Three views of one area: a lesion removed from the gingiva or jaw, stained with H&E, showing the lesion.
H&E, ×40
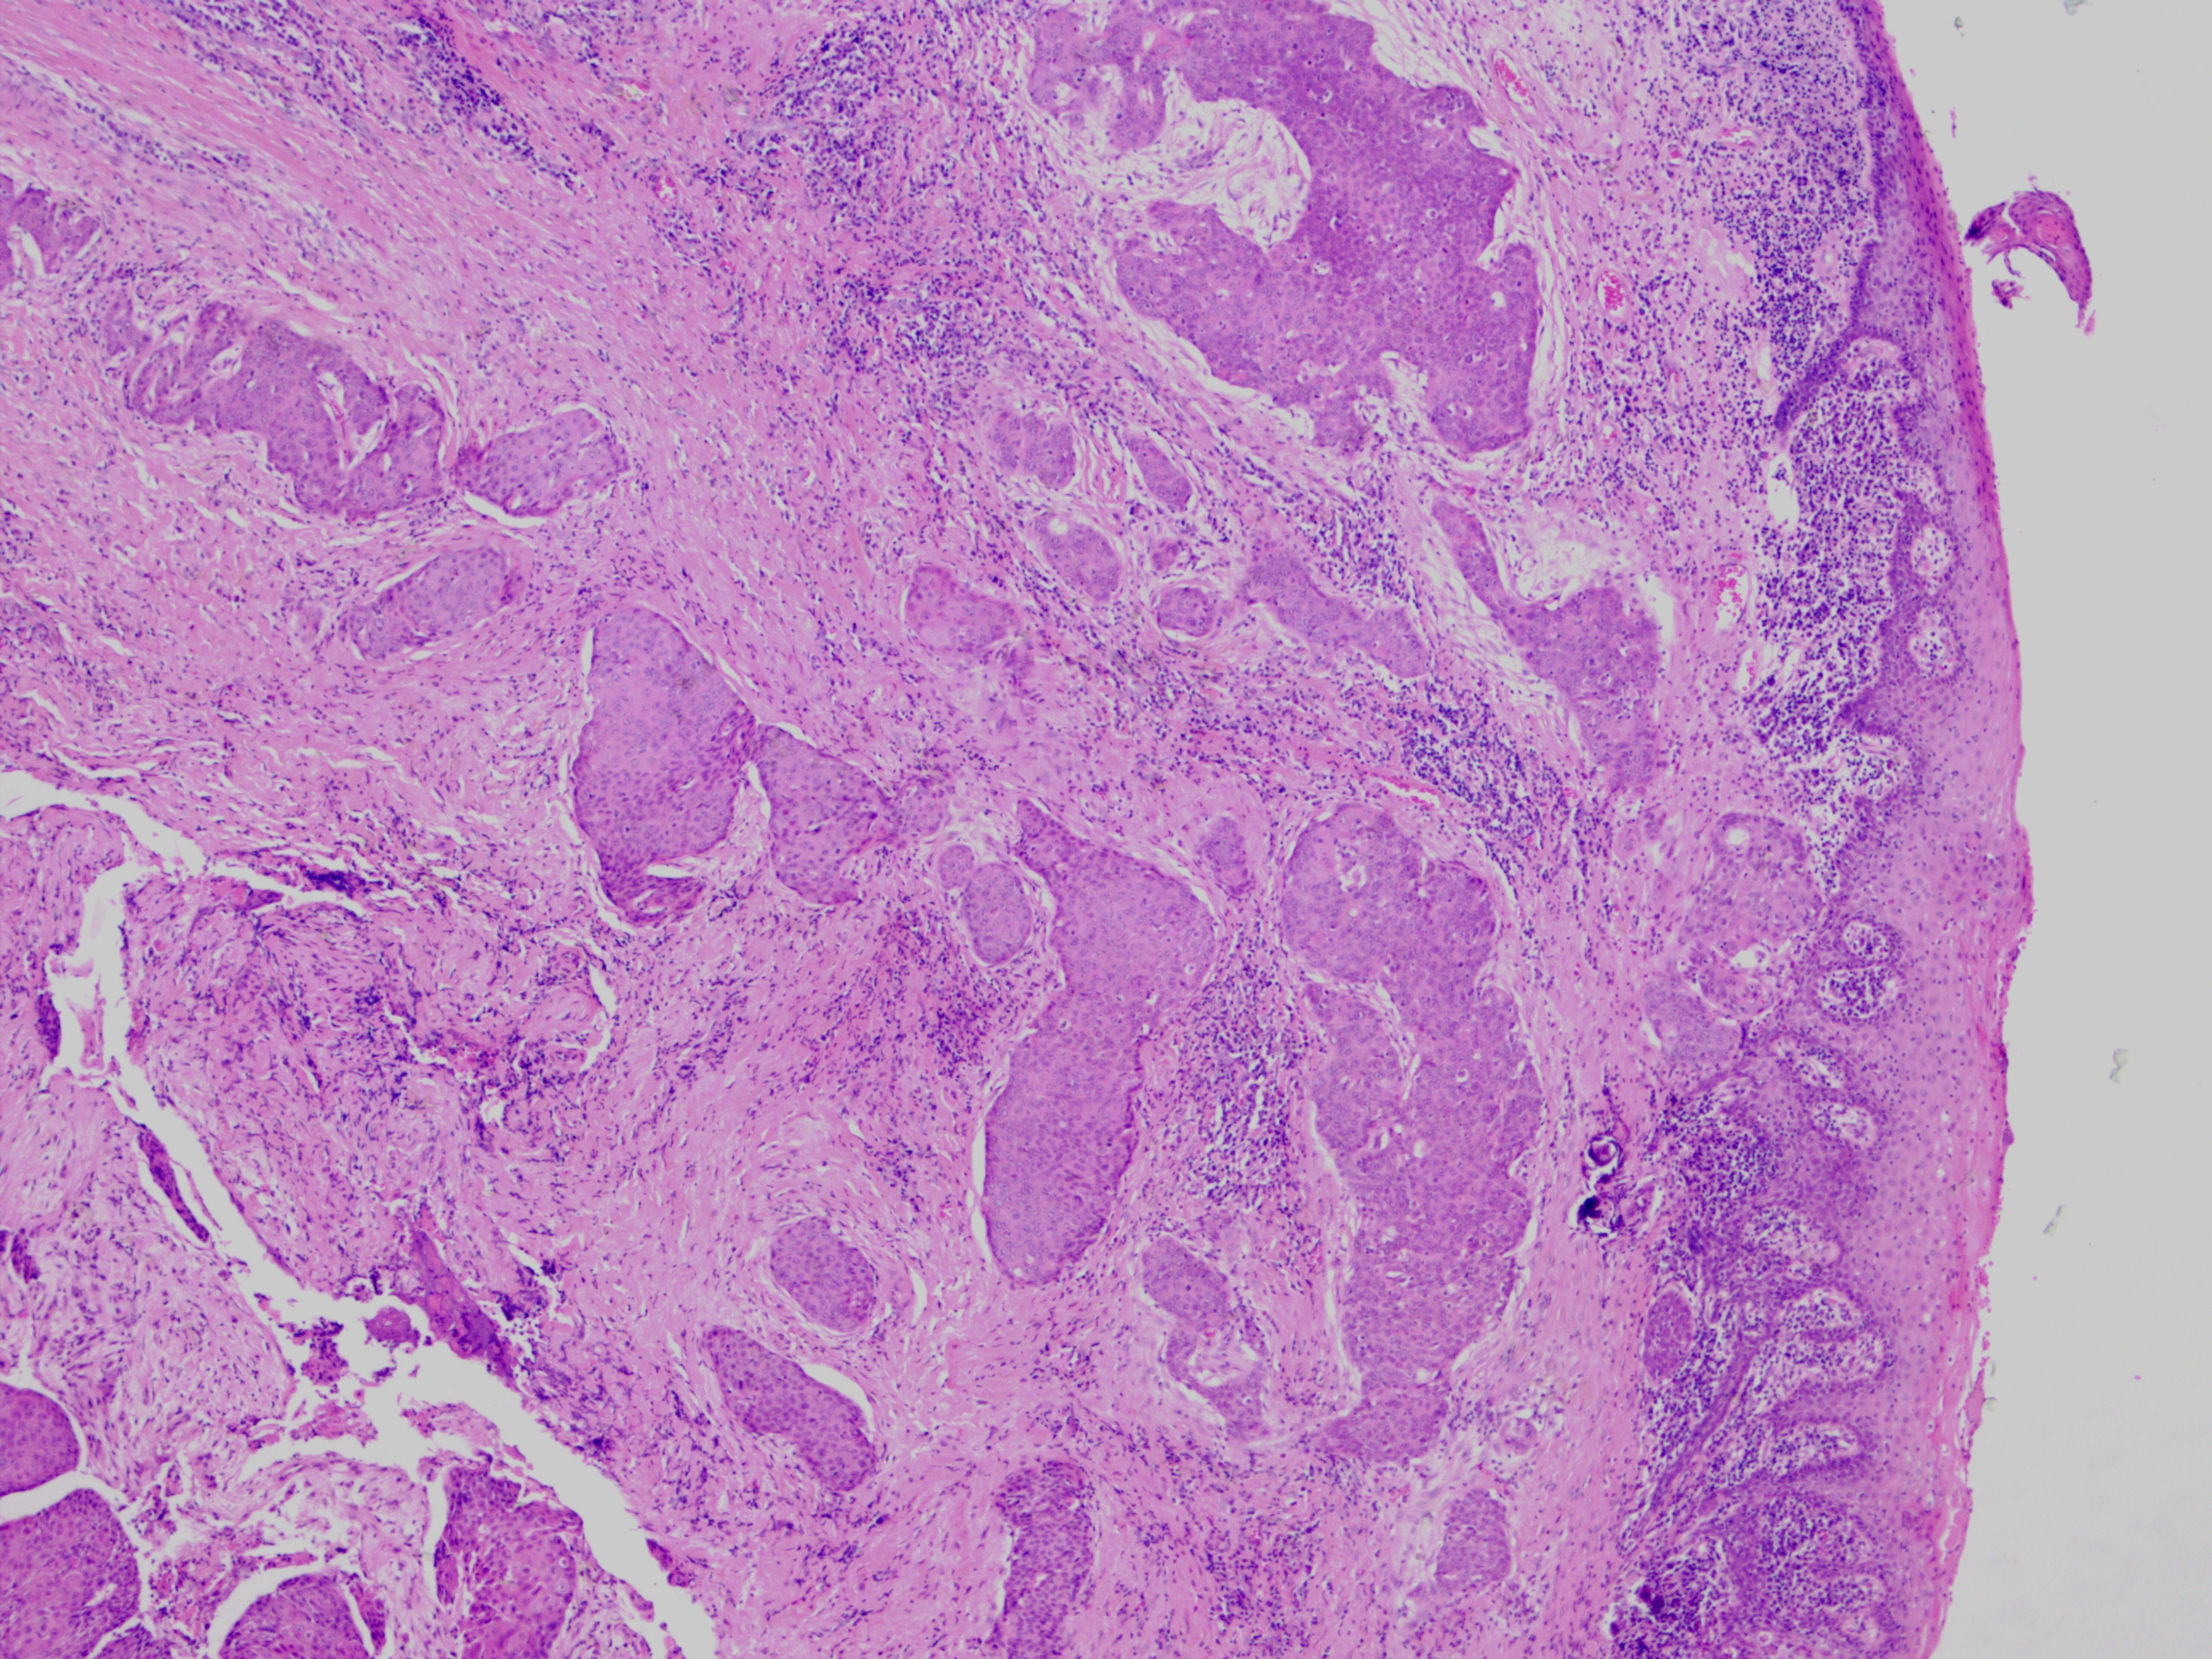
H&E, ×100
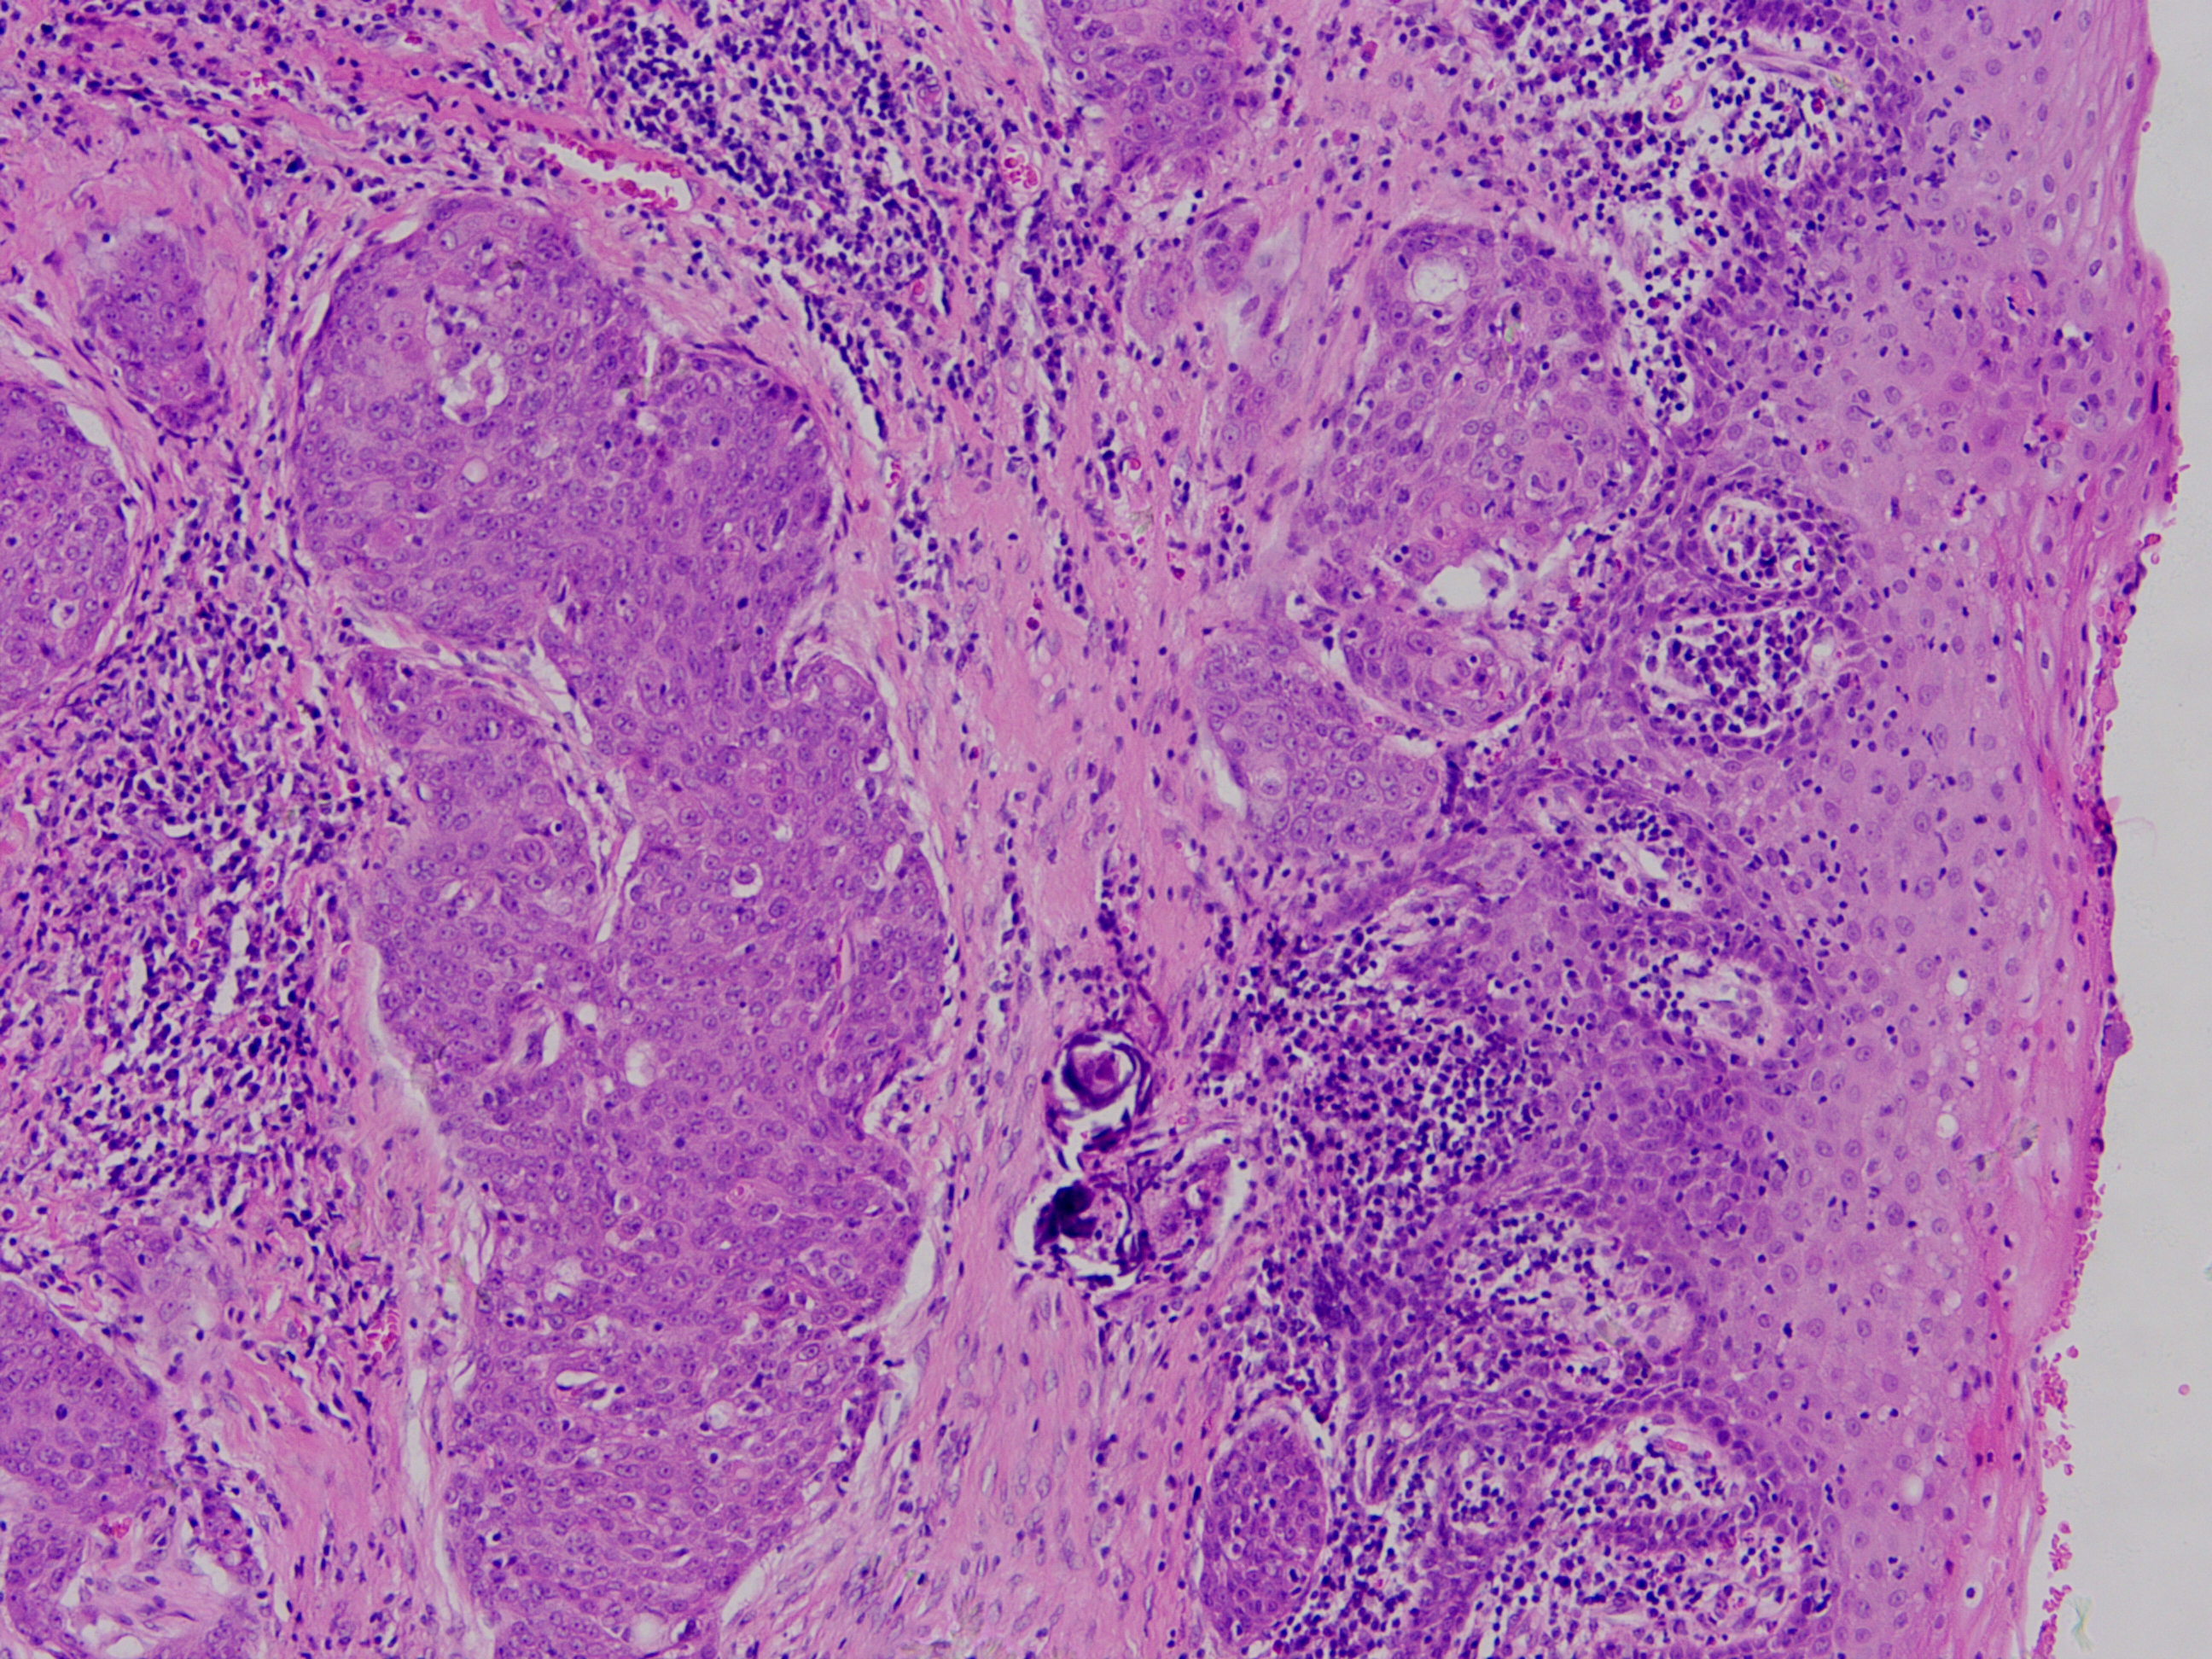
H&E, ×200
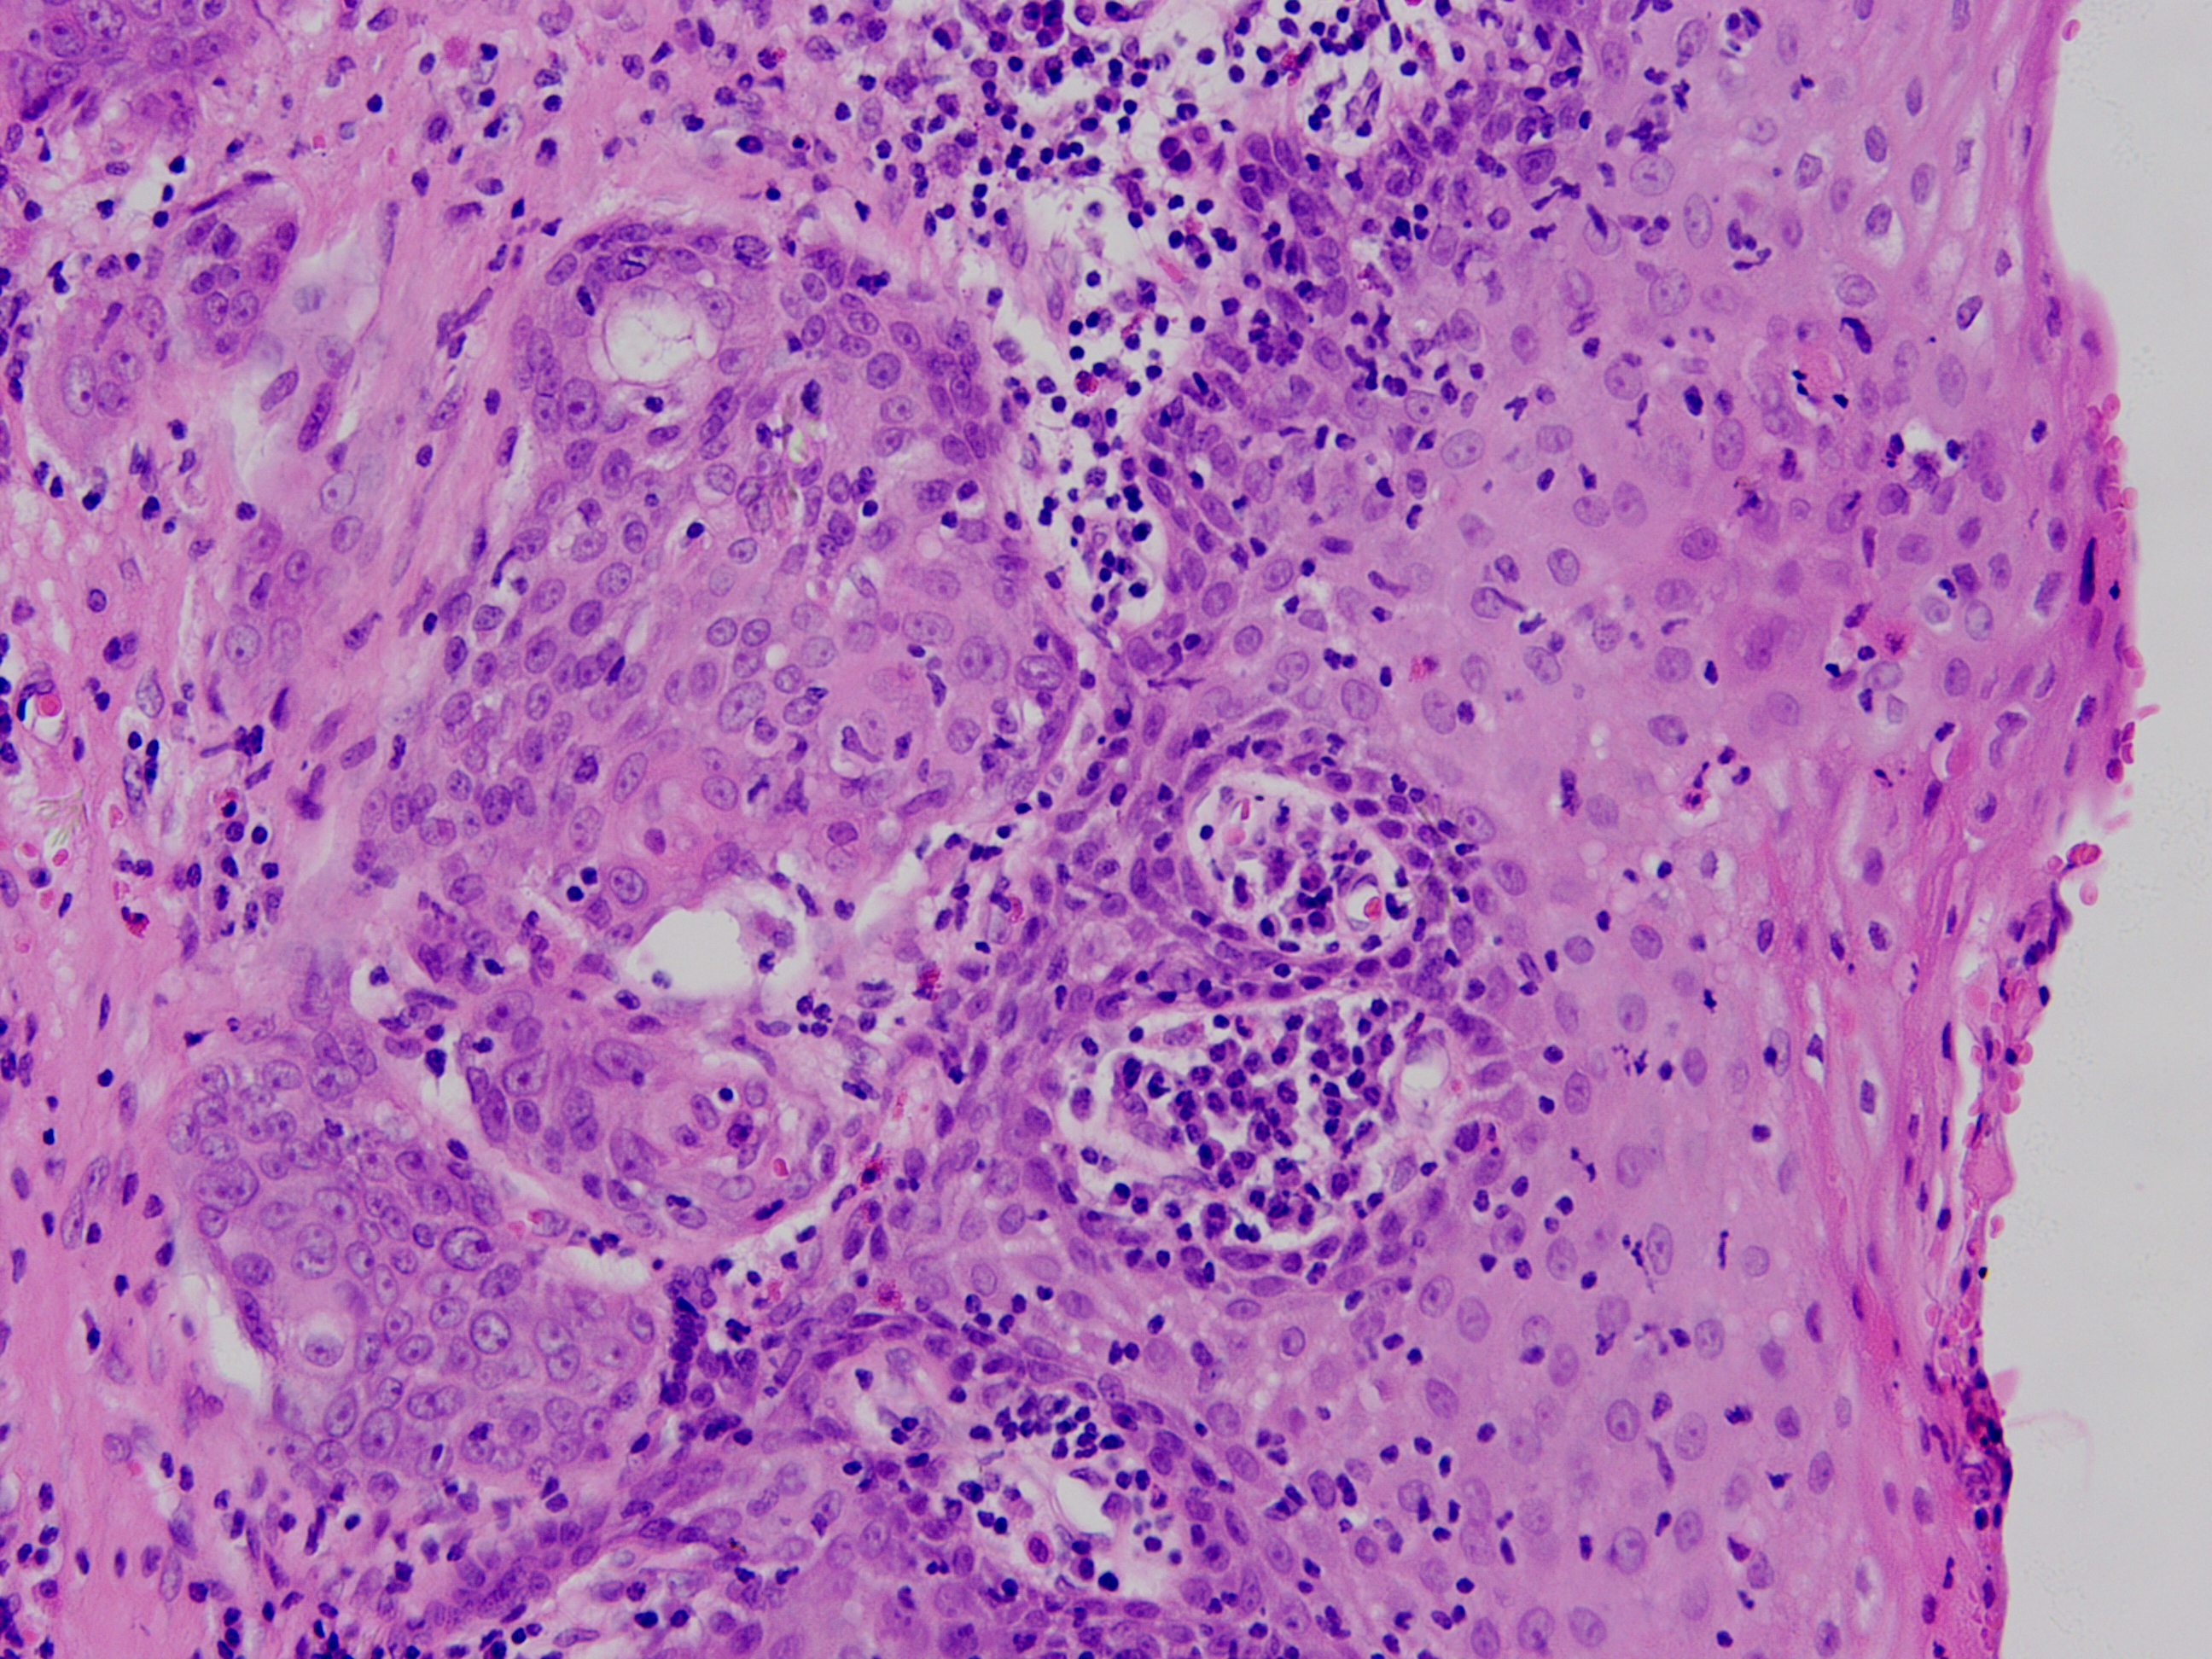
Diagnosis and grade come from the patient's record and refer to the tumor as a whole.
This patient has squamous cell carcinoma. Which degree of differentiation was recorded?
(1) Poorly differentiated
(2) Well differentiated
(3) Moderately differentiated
Moderately differentiated (option 3).